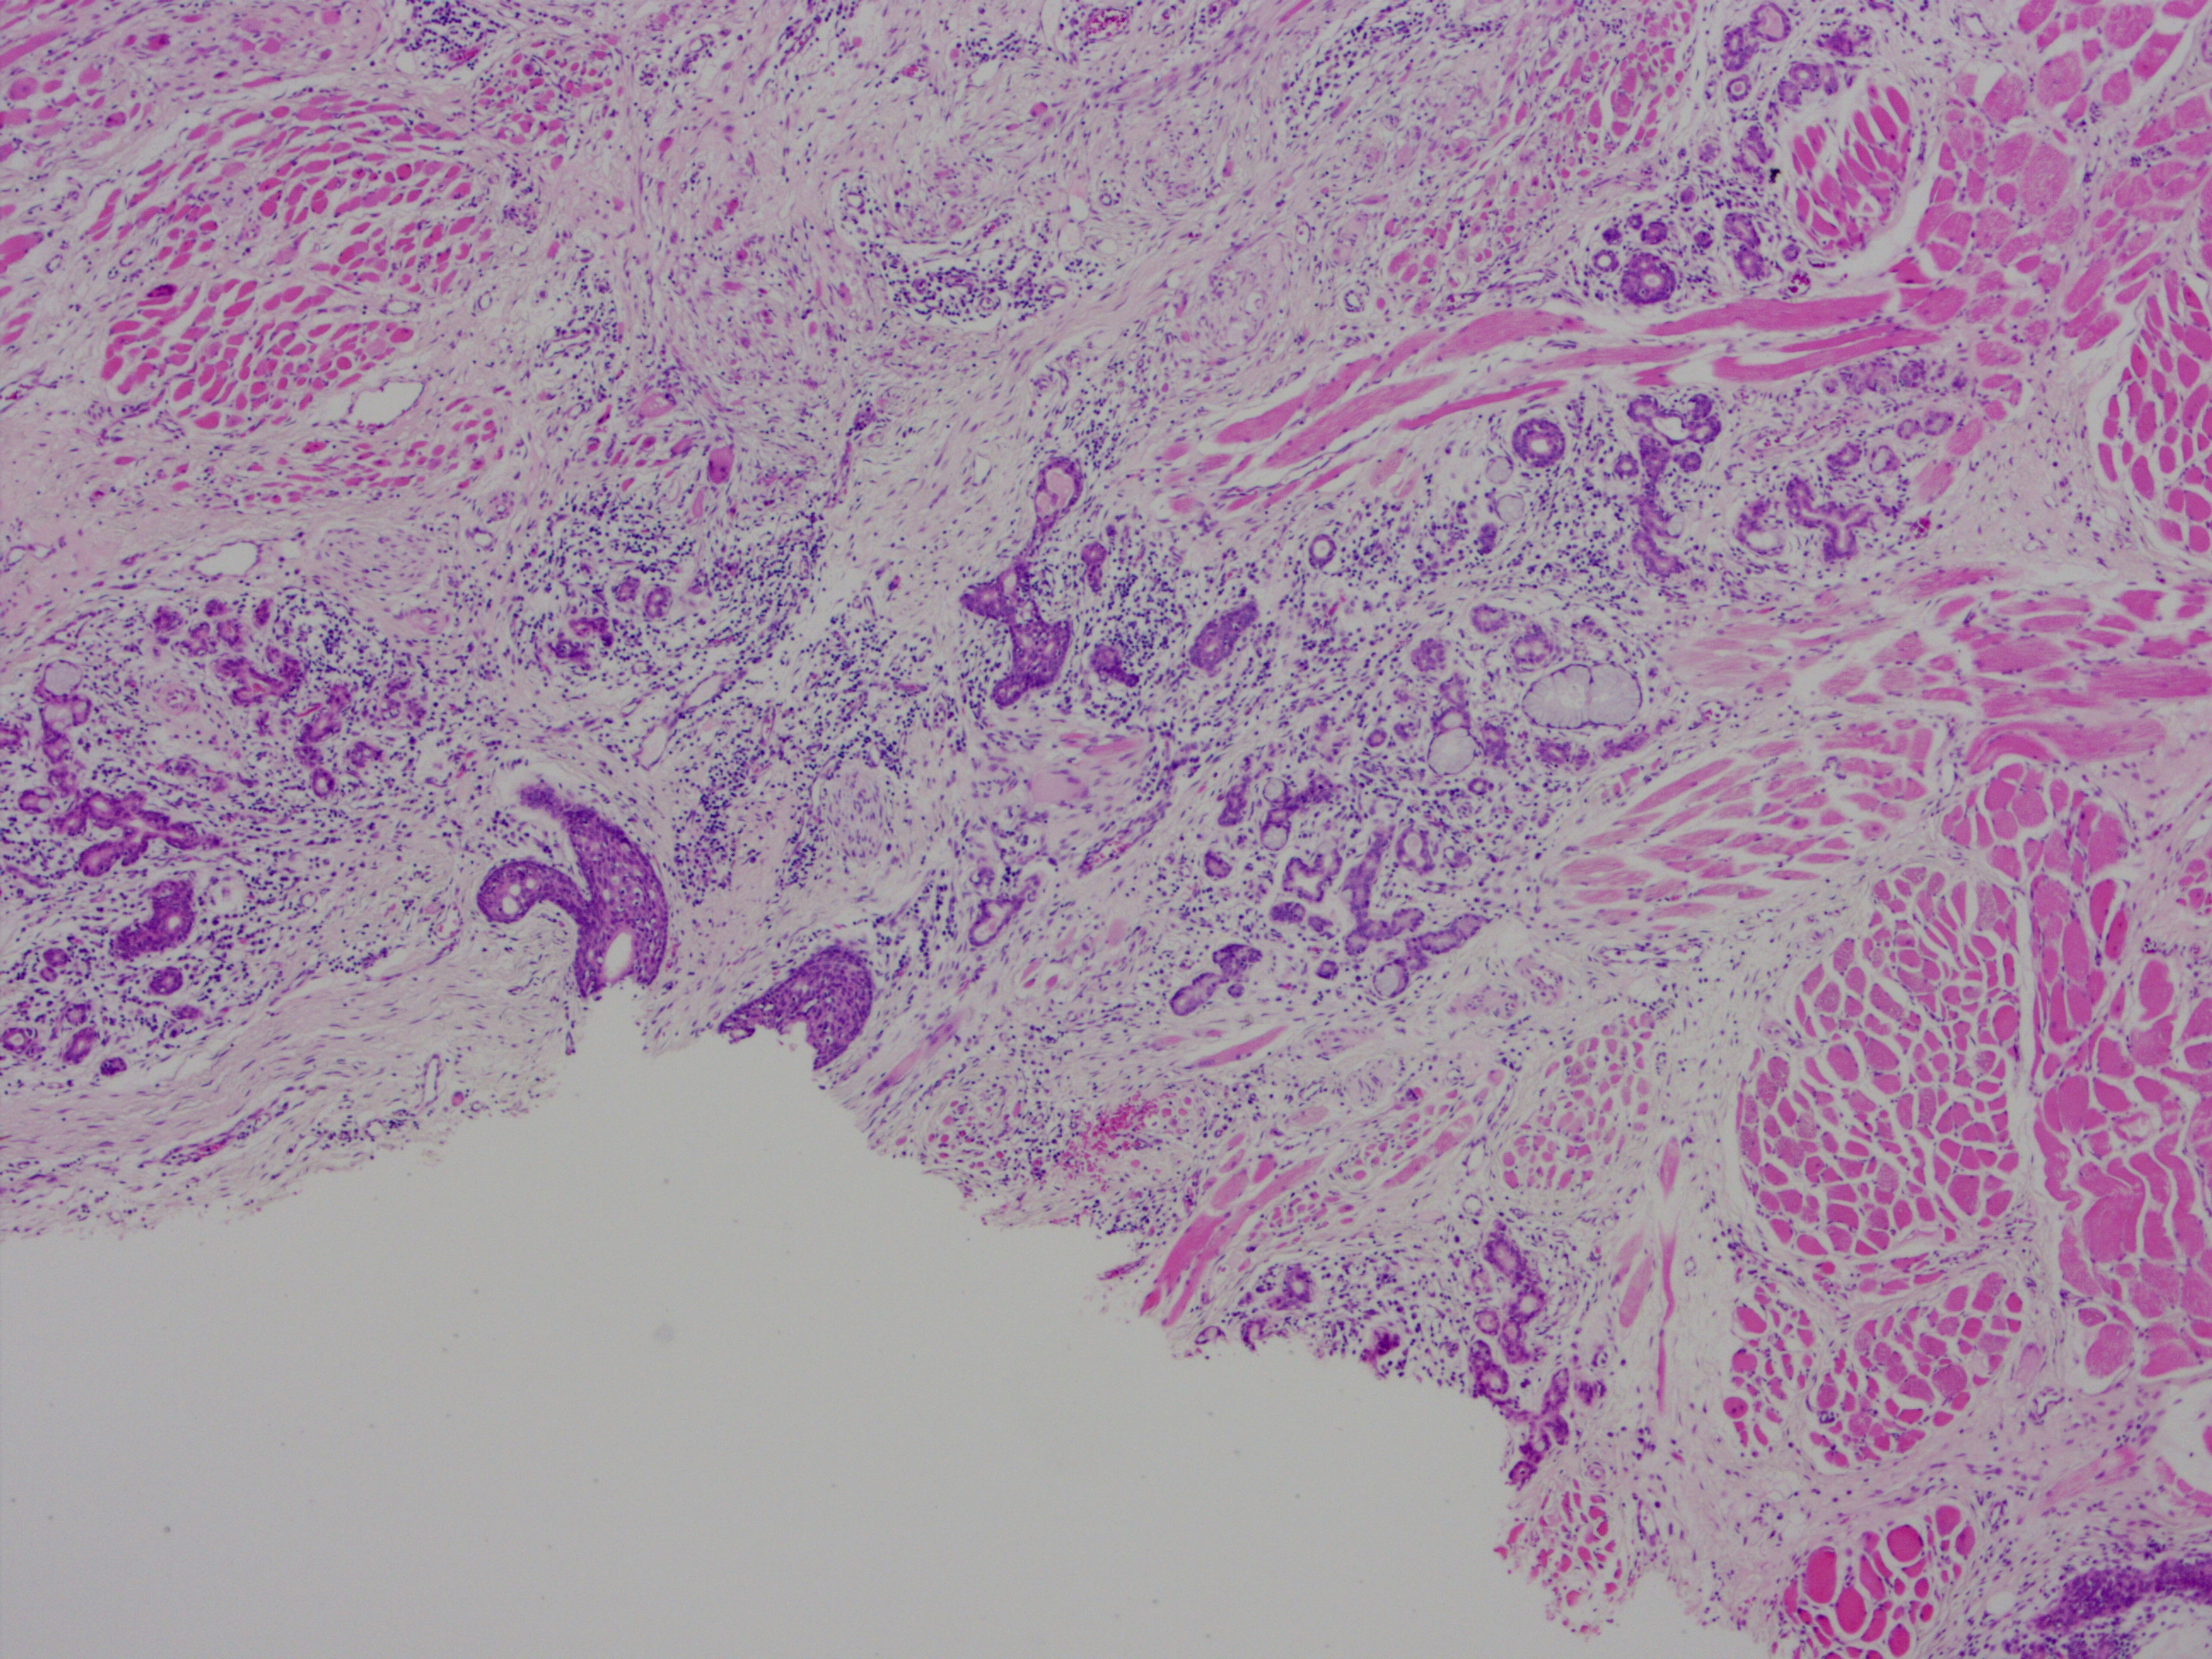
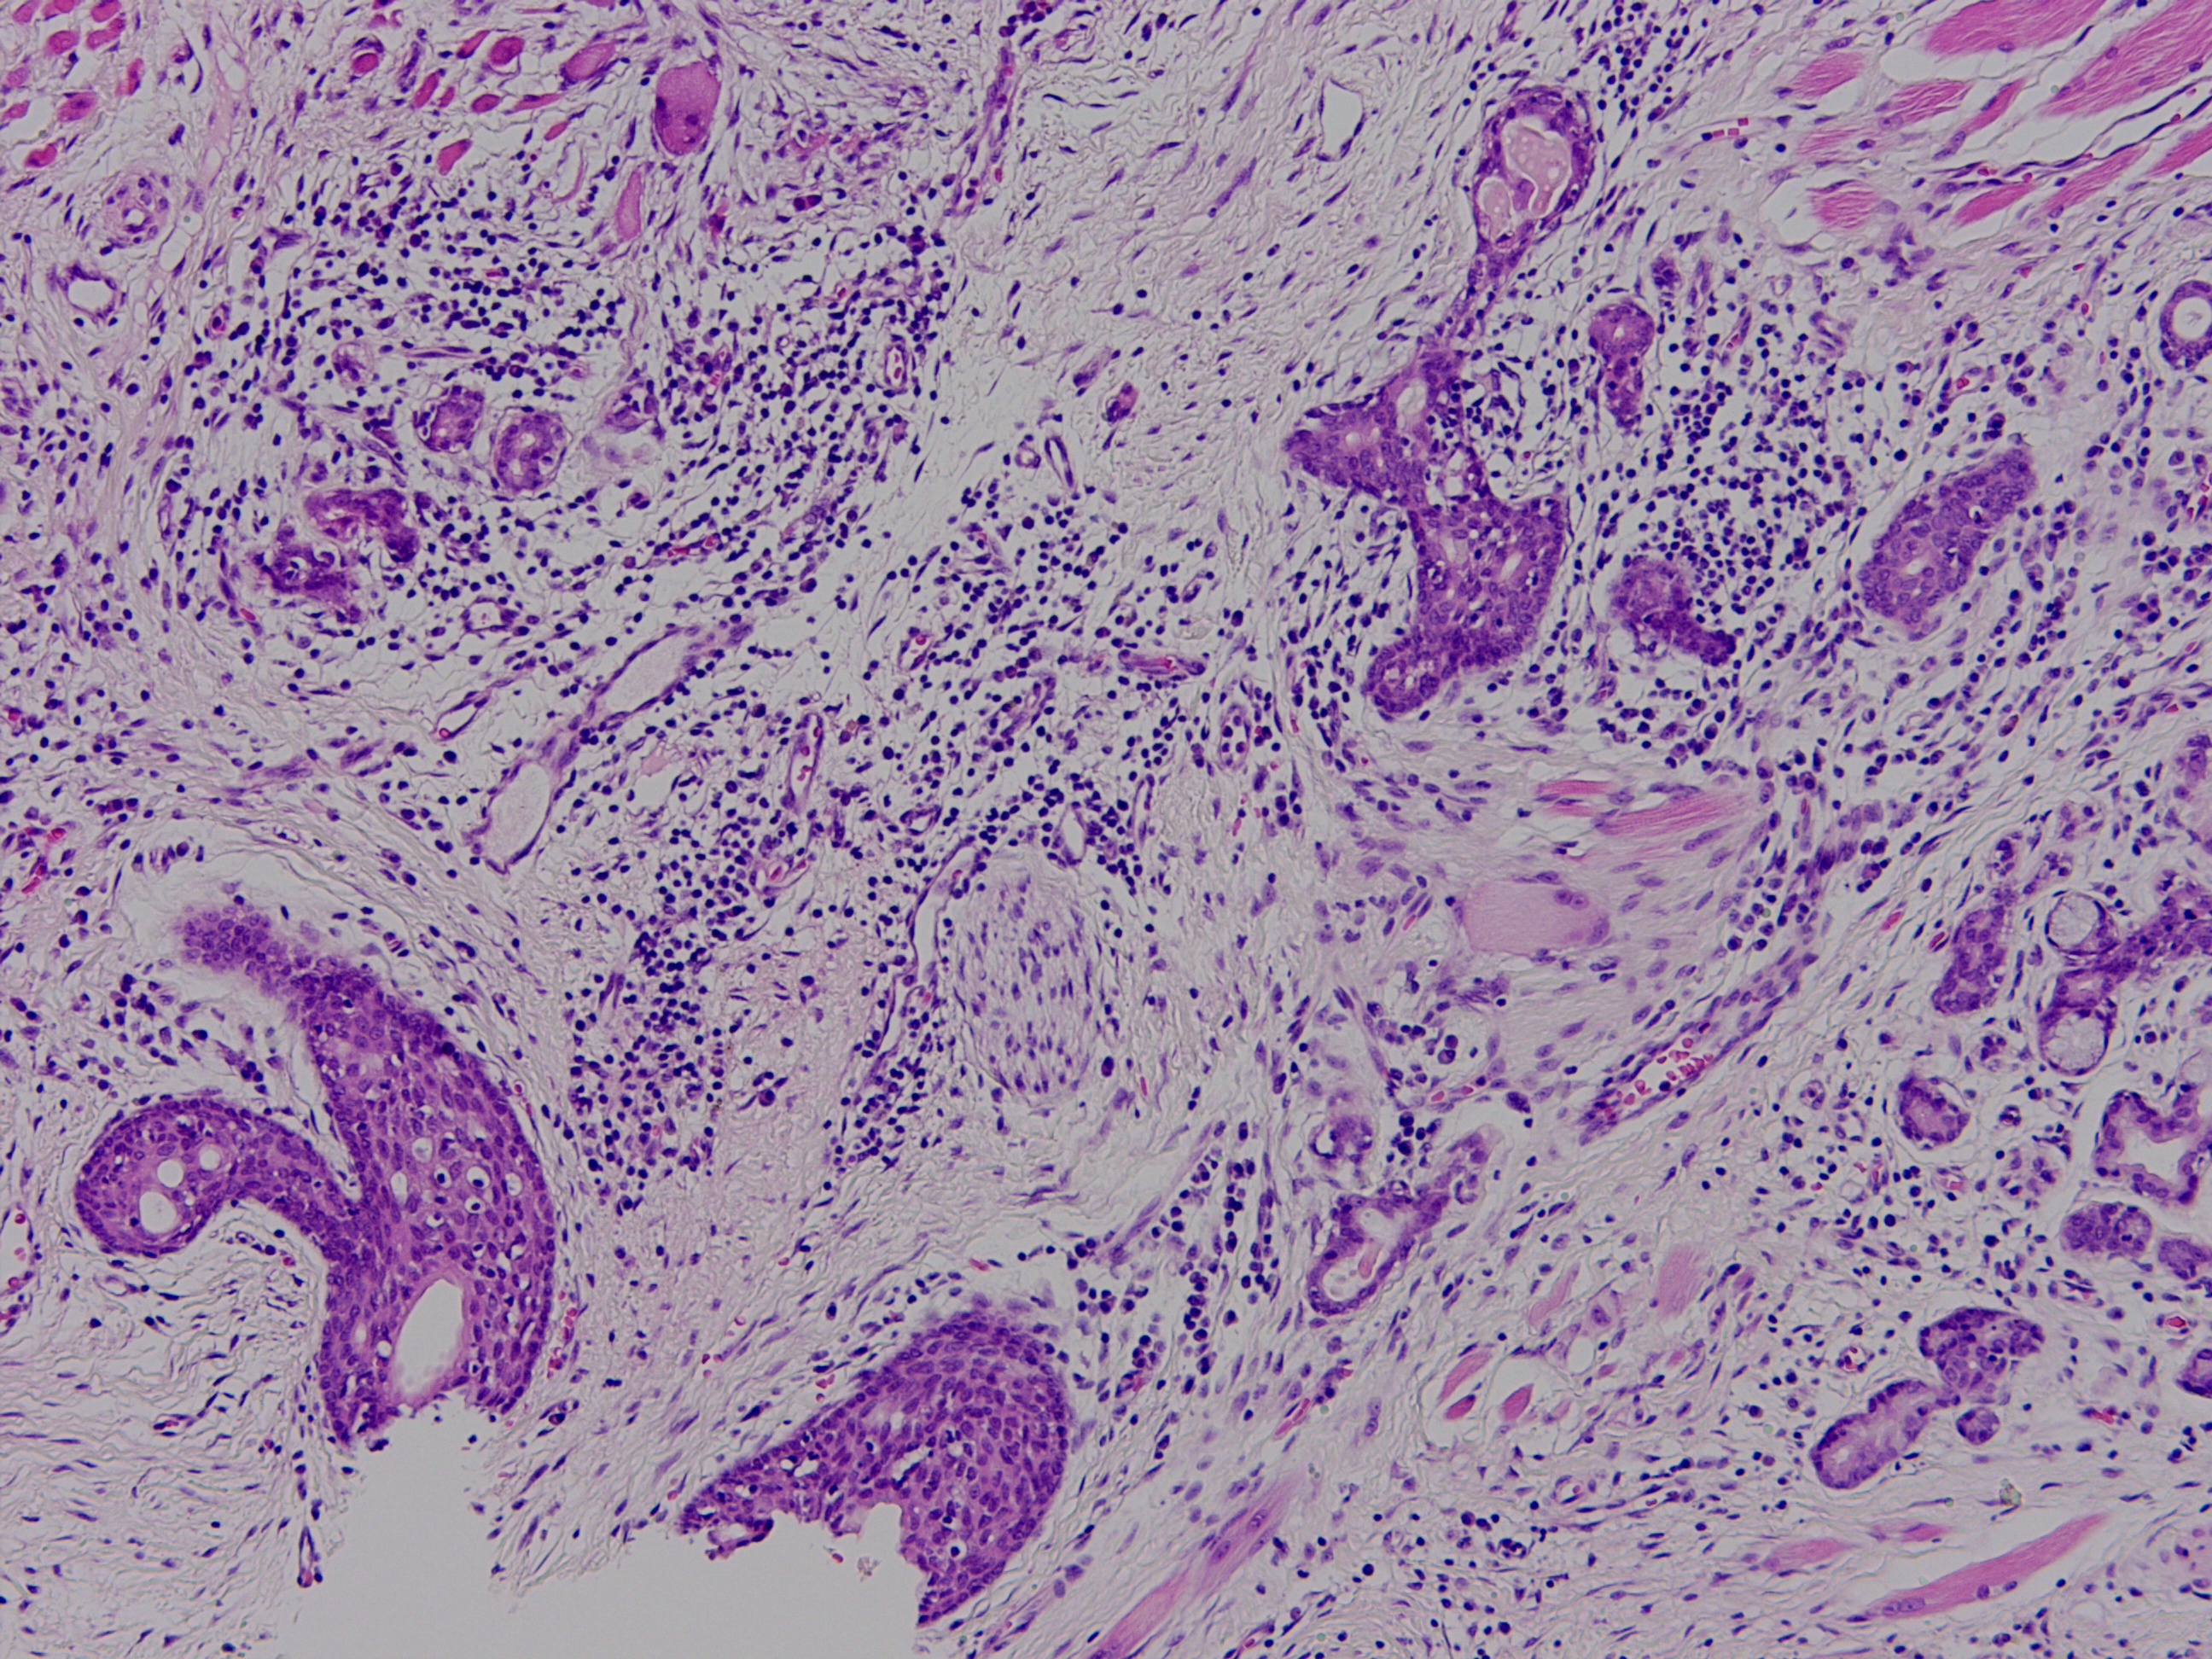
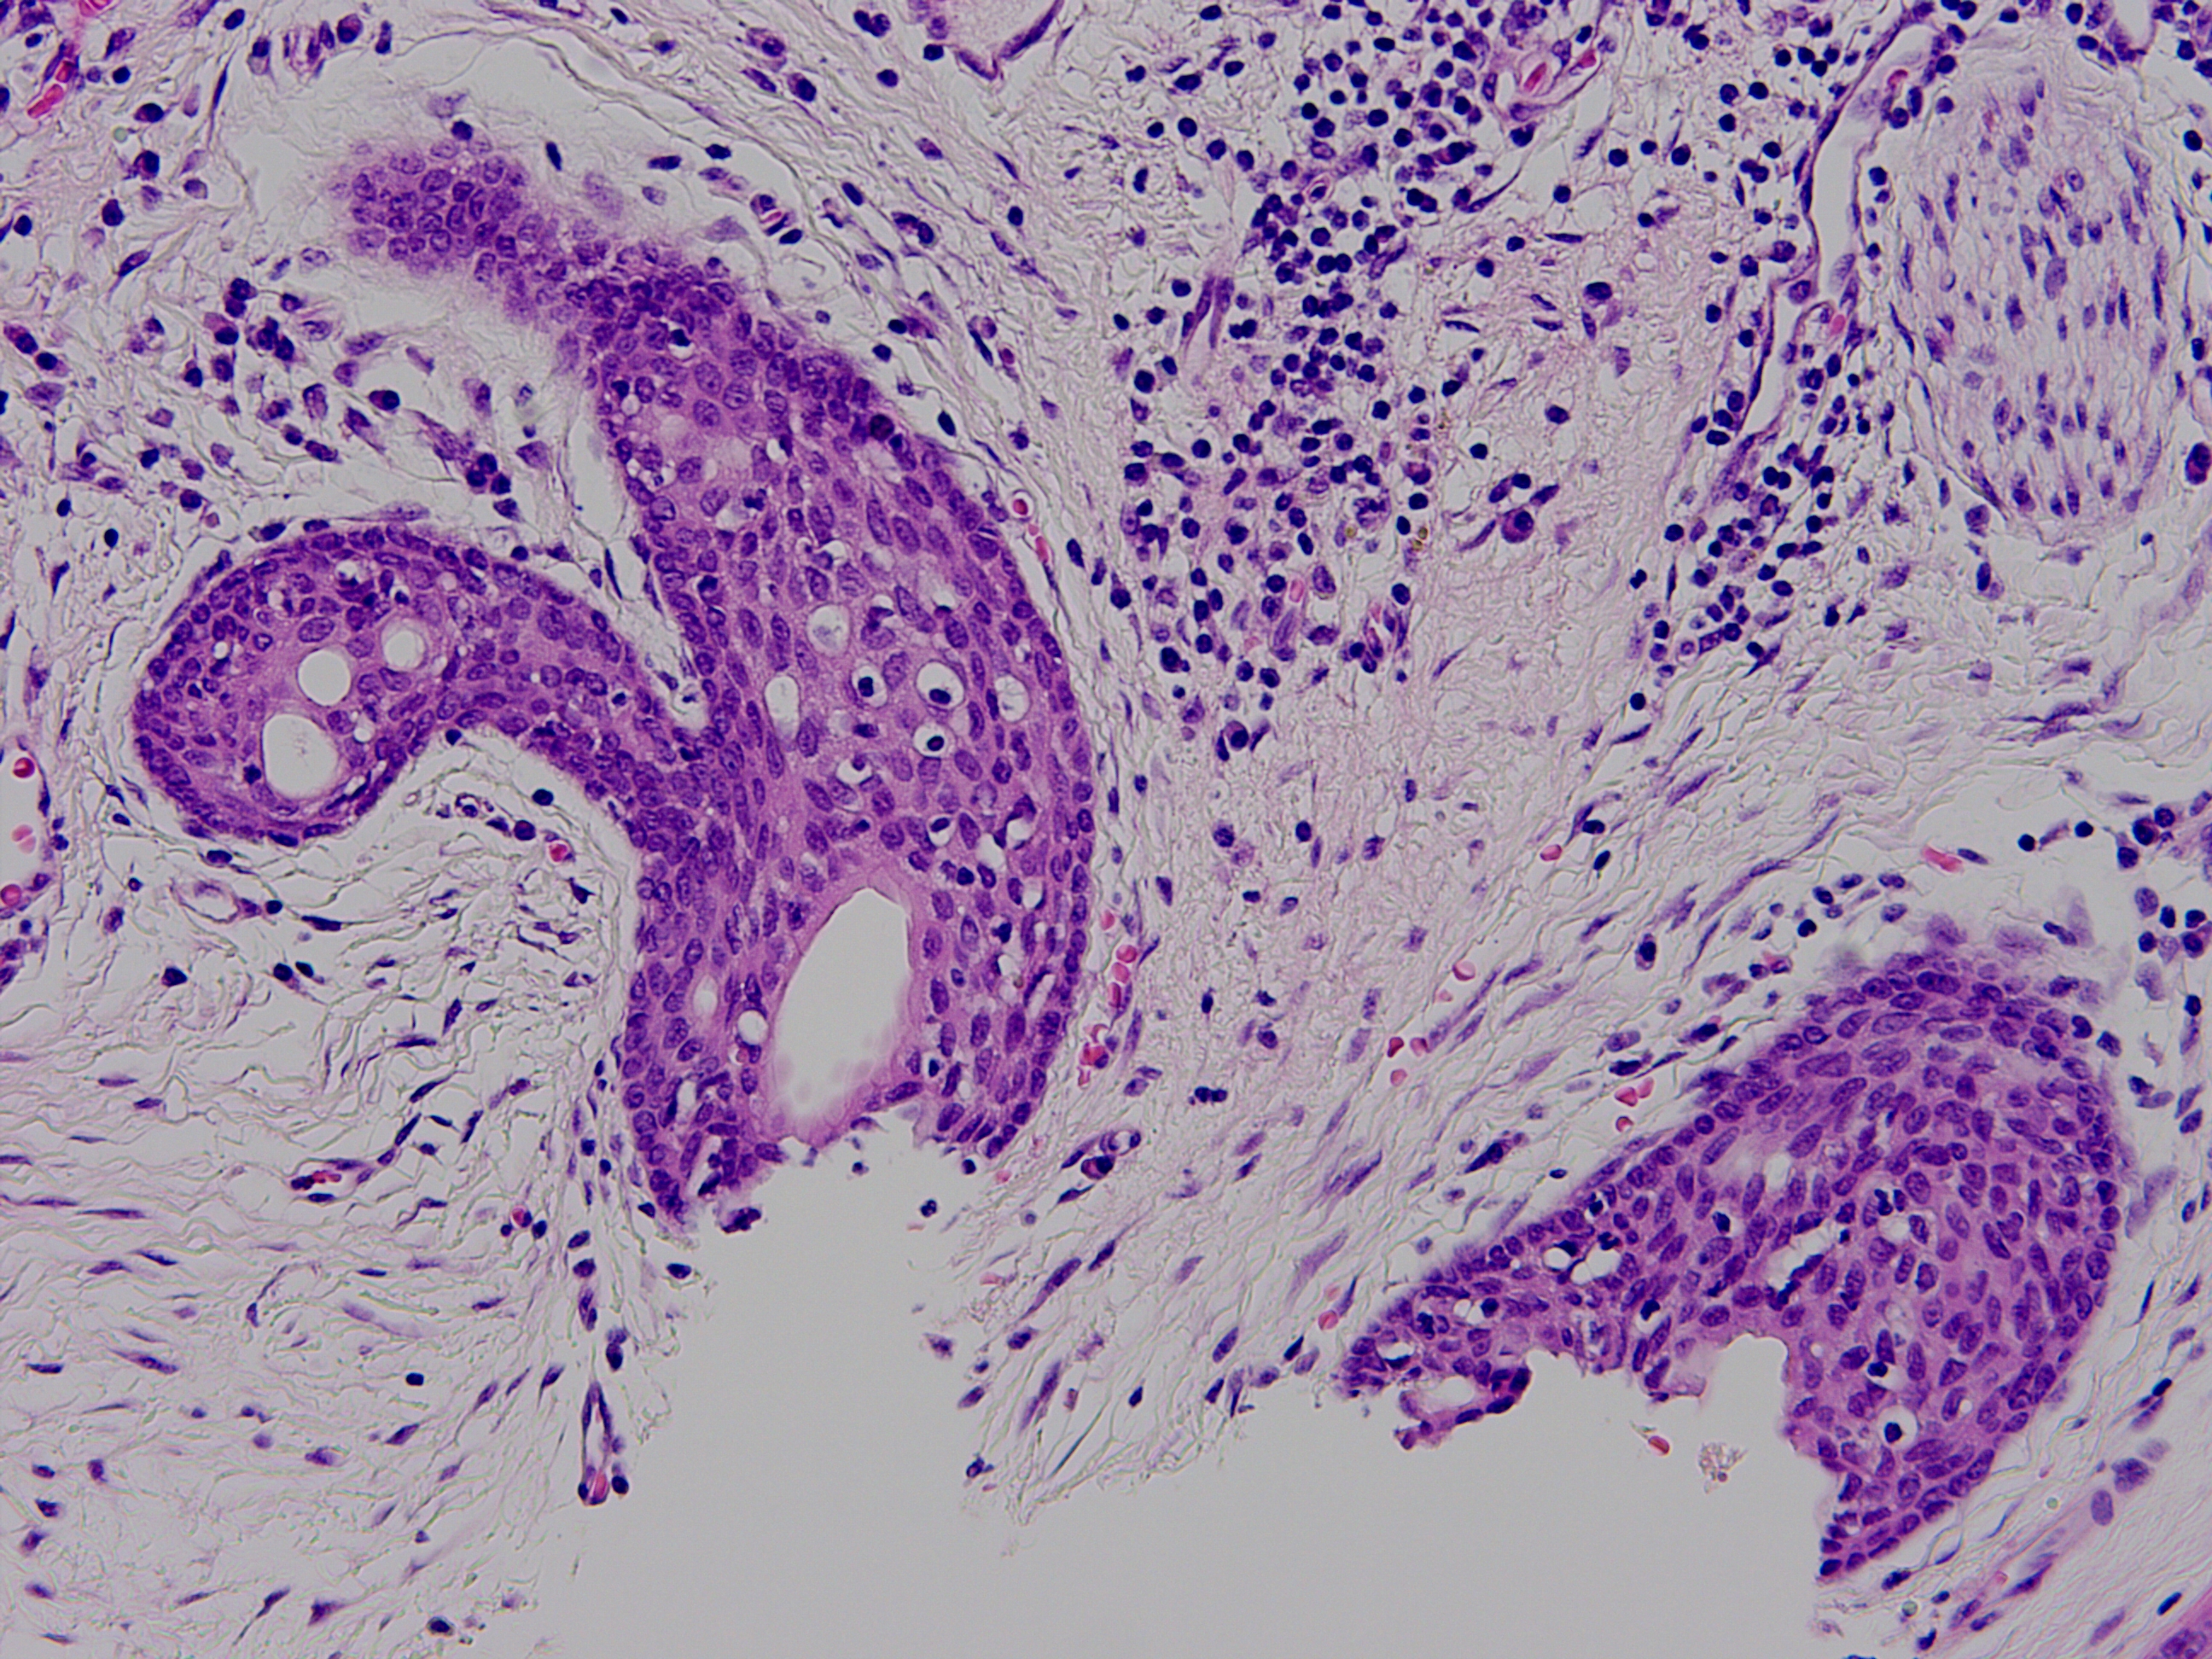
Formalin-fixed, paraffin-embedded tissue from the tongue, stained with H&E; three views of one area from the lesion at ×40, ×100 and ×200, in that order.
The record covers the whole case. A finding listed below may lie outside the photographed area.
The recorded diagnosis is squamous cell carcinoma, poorly differentiated. The record also documents regional lymph node metastasis. No evidence of vascular invasion or perineural invasion is recorded. The record gives the resection margin as clear of tumor.